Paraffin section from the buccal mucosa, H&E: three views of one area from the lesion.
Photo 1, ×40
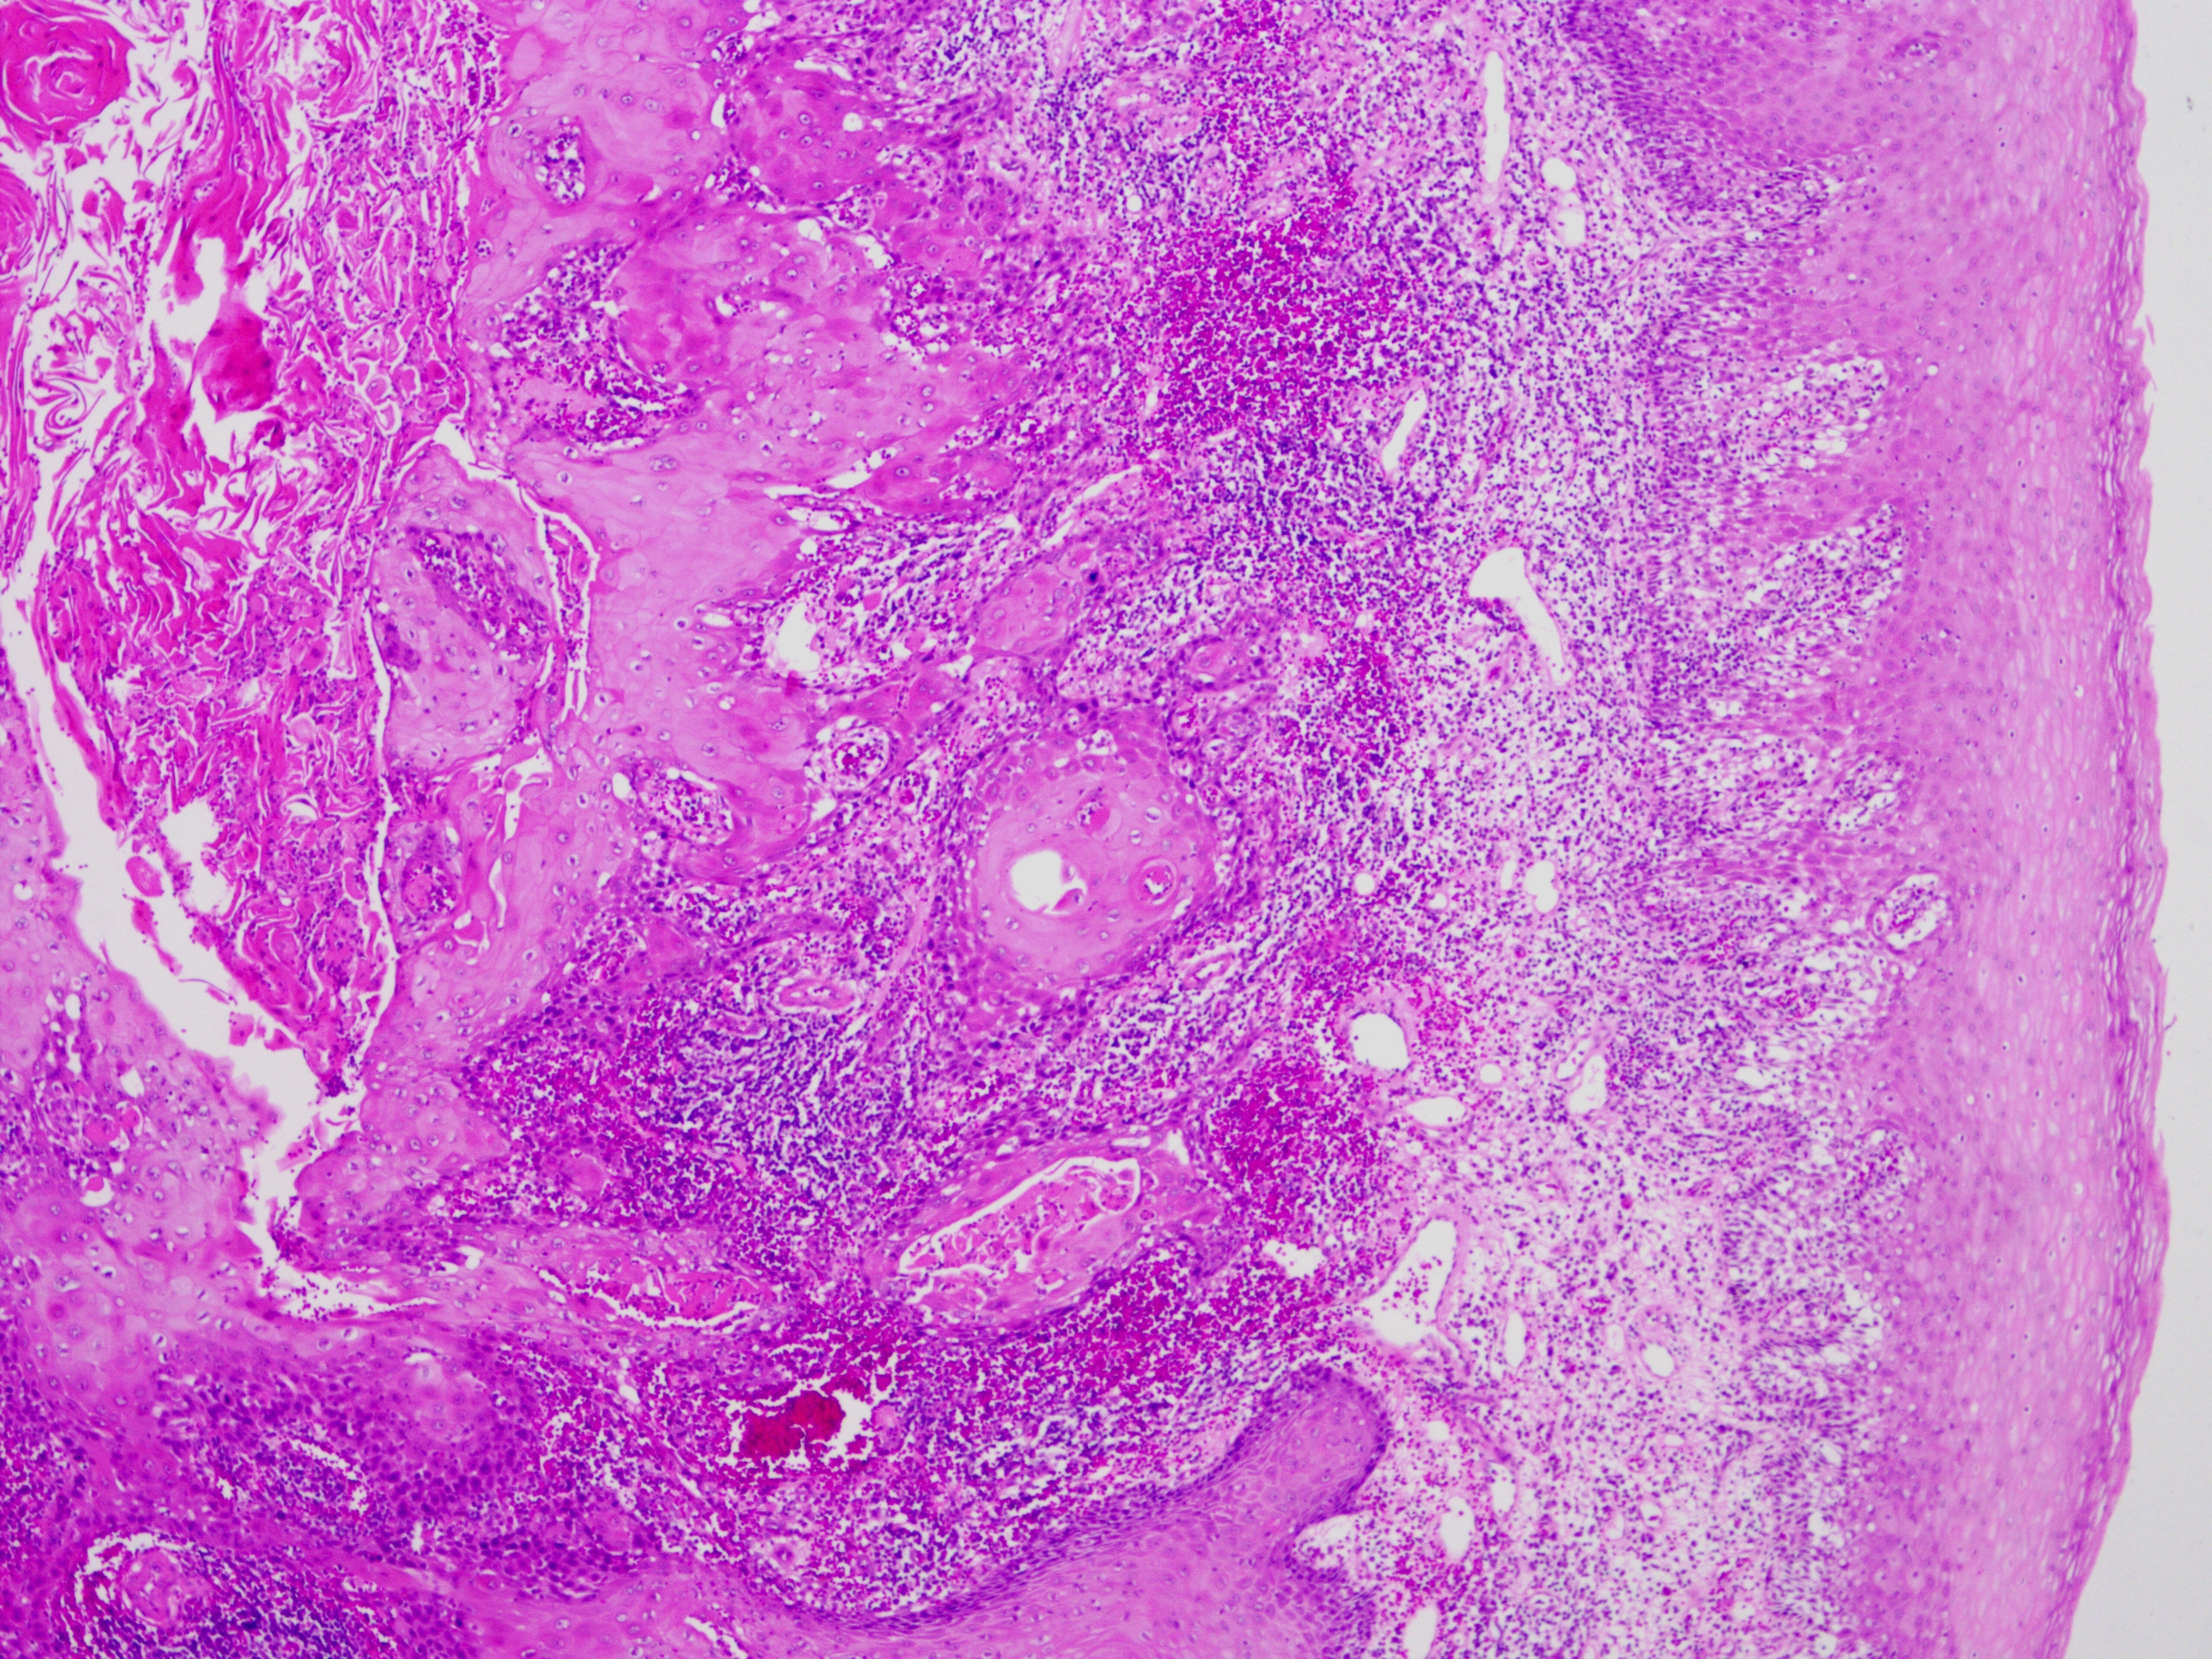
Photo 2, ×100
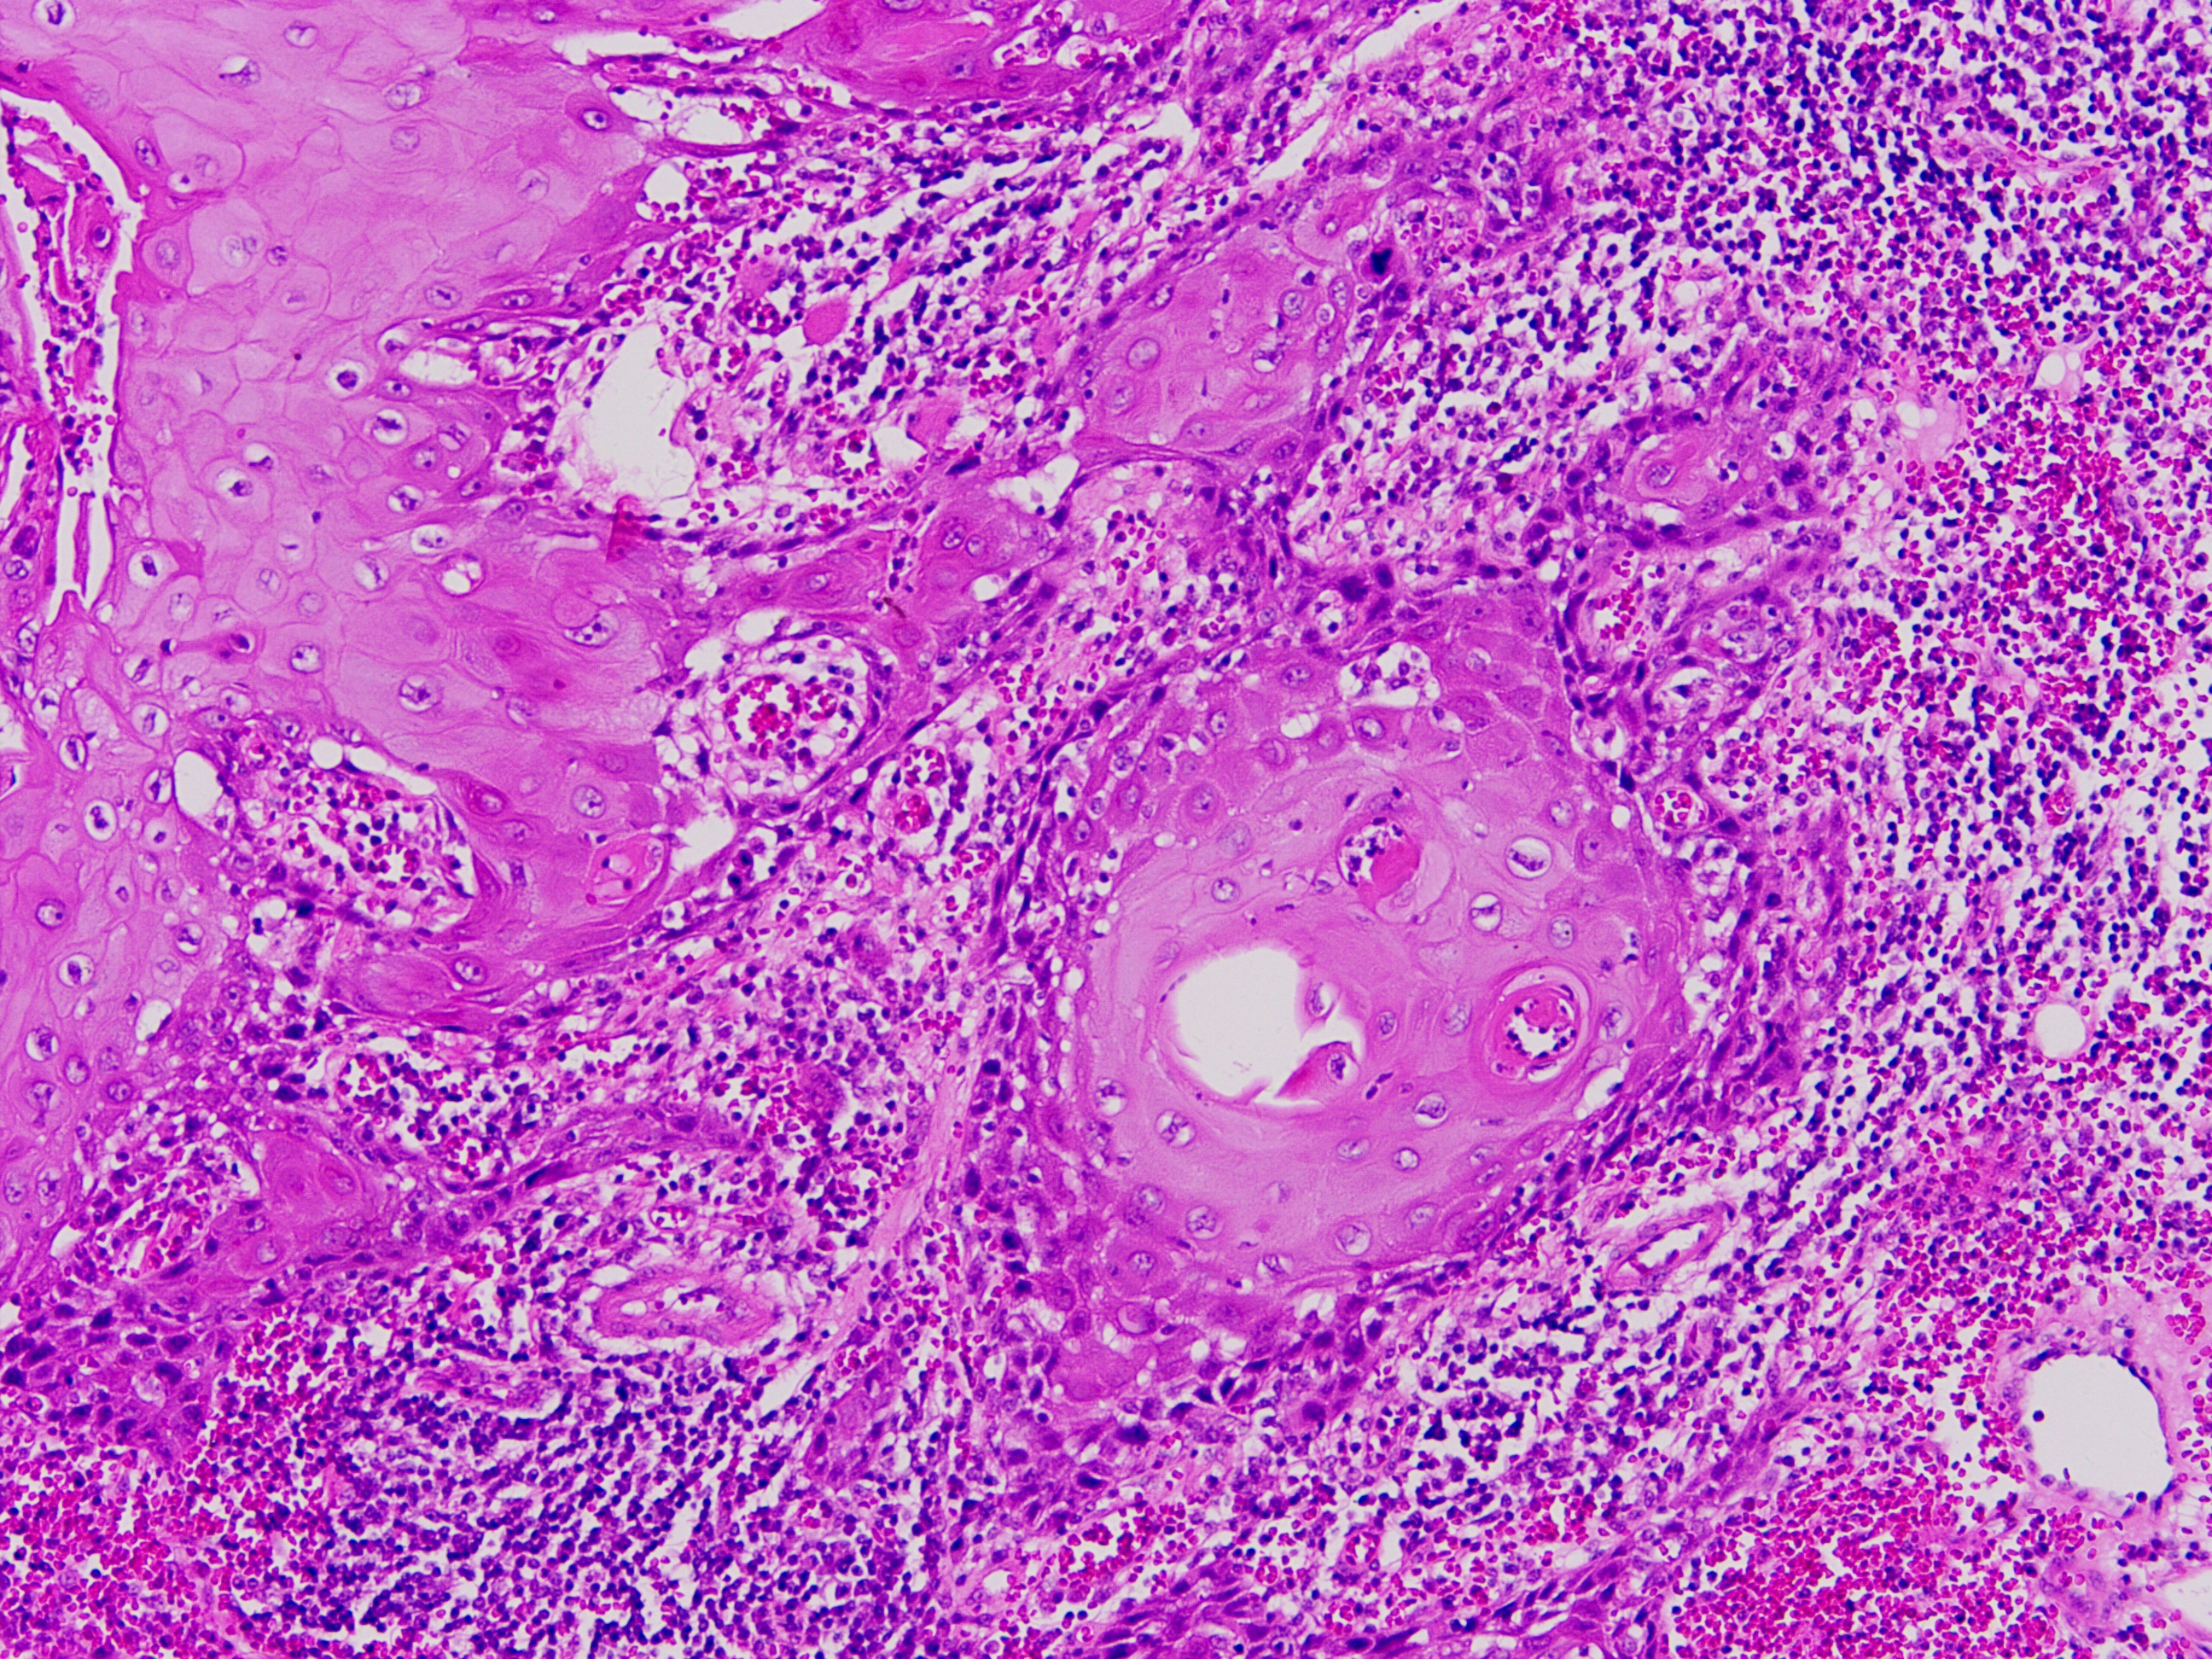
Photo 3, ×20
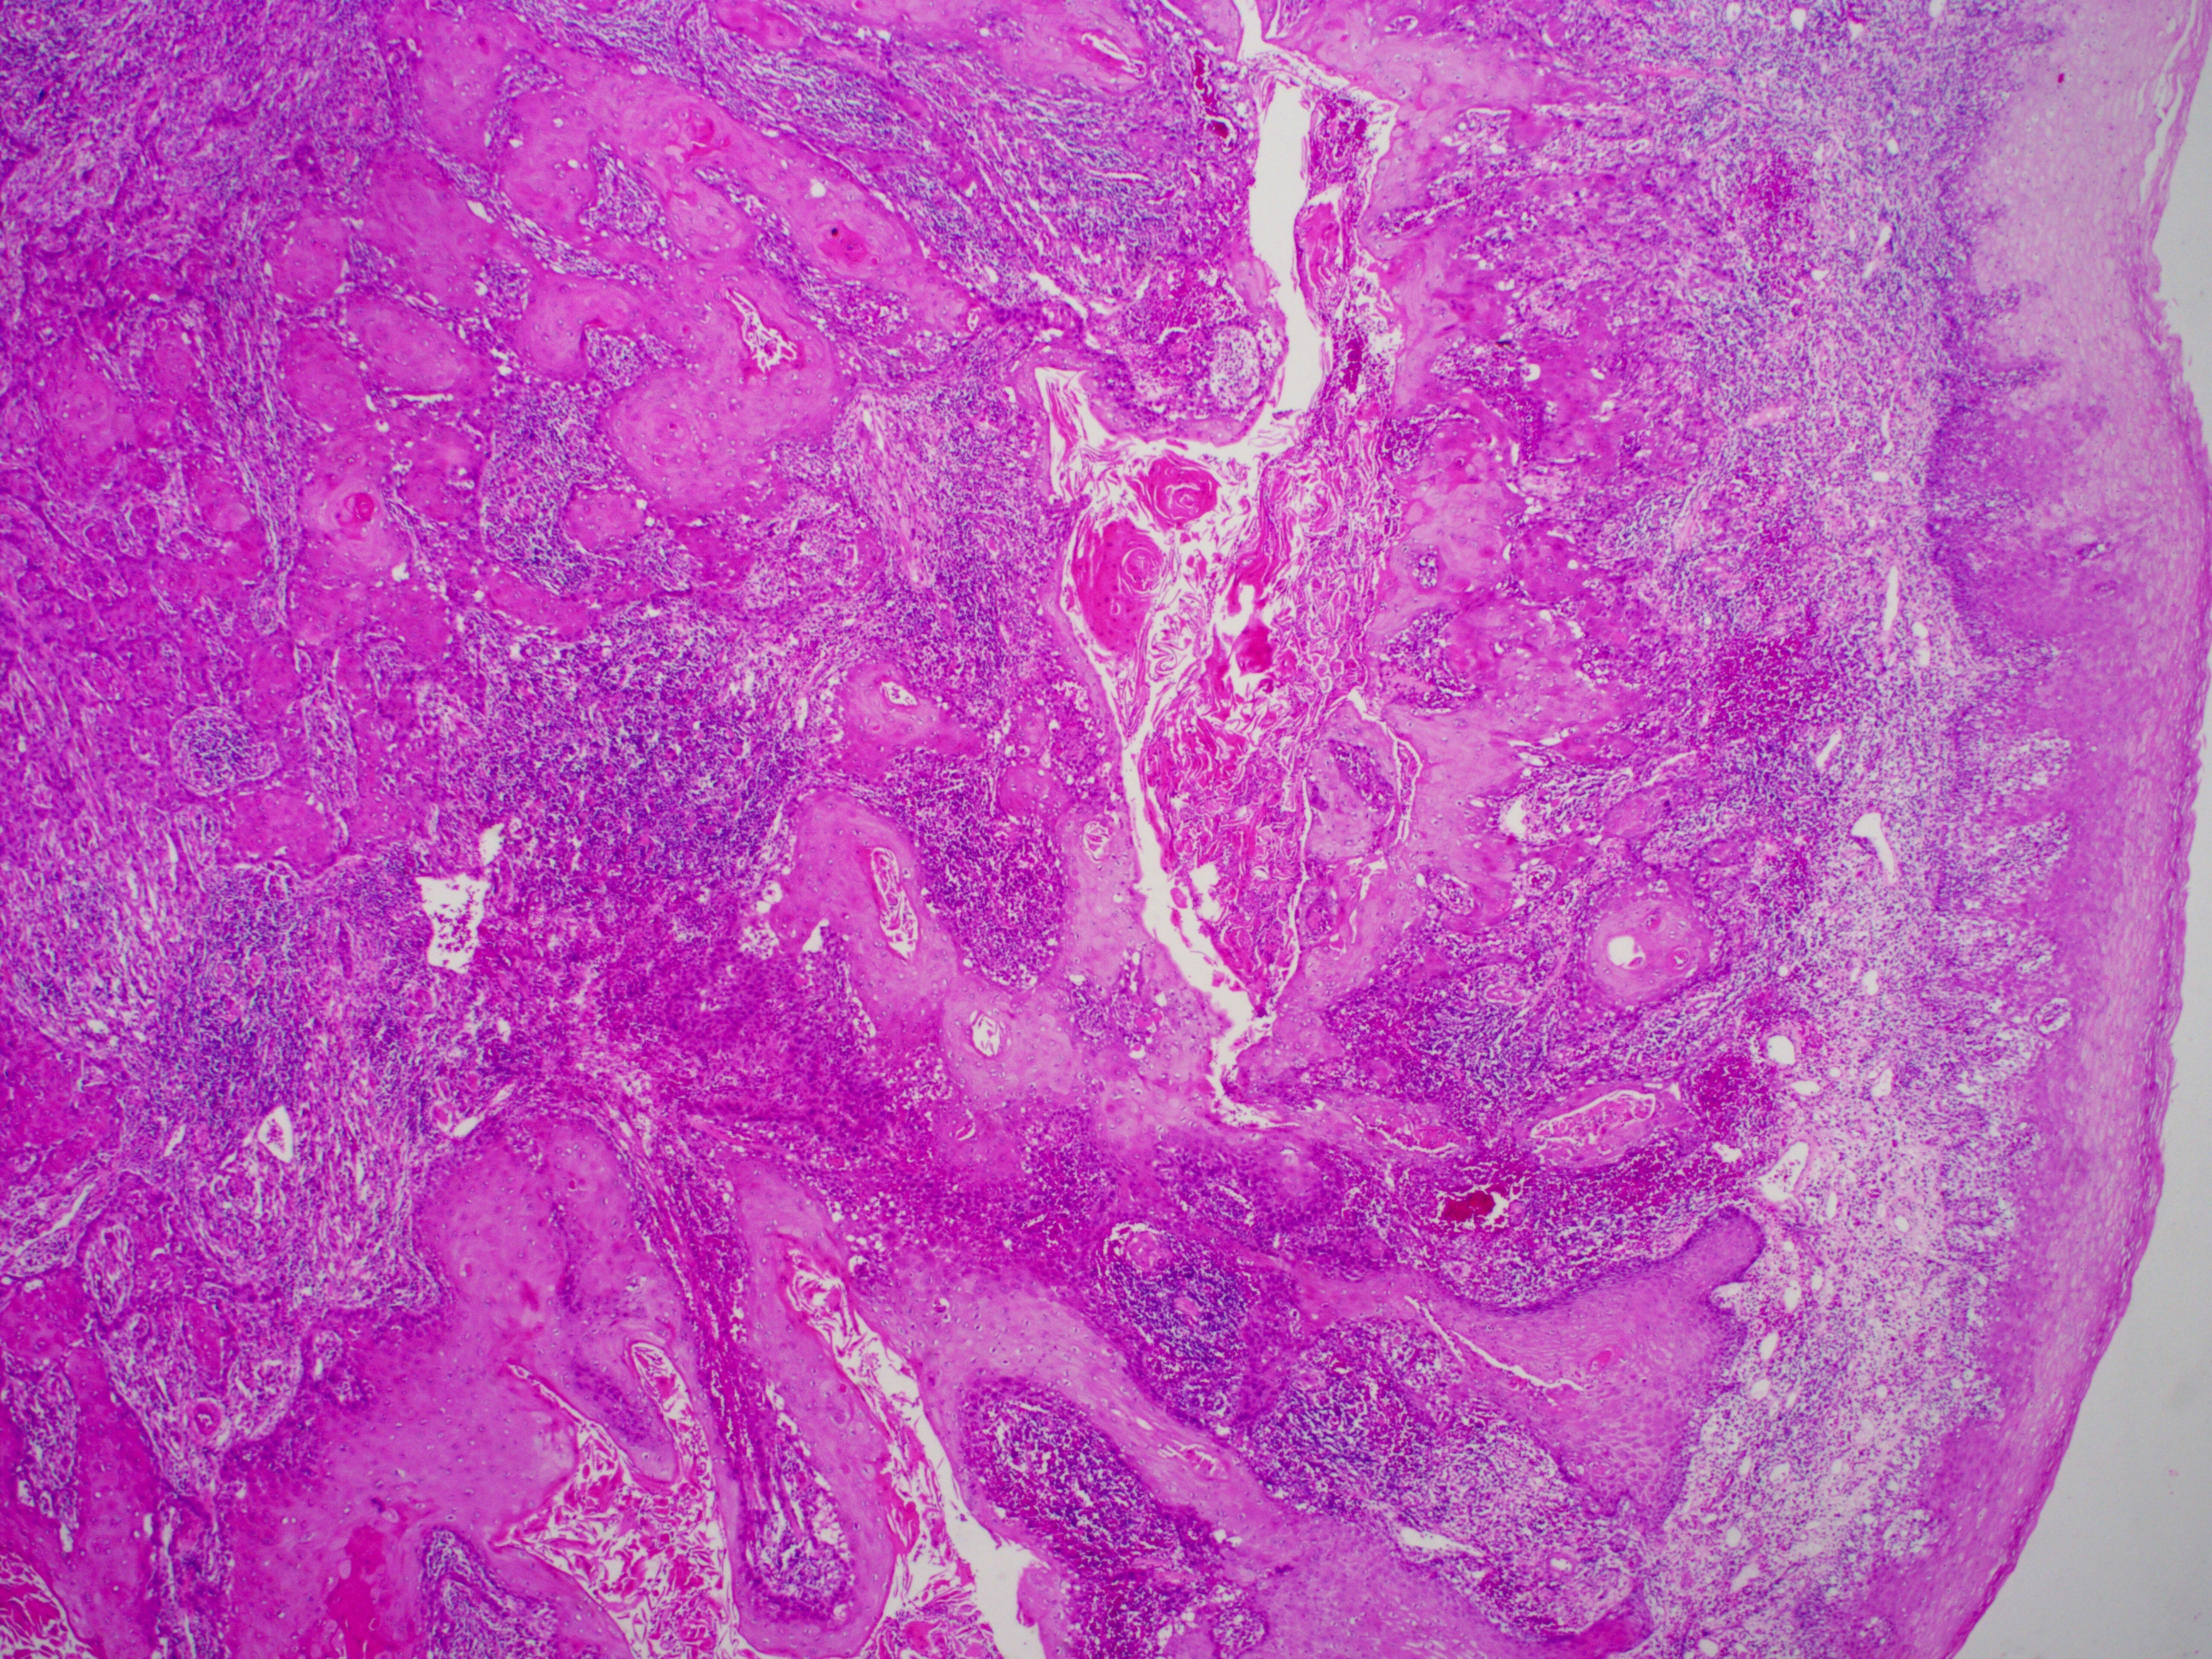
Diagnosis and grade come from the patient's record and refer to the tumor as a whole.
Diagnosis: squamous cell carcinoma
Tumor differentiation: moderately differentiated